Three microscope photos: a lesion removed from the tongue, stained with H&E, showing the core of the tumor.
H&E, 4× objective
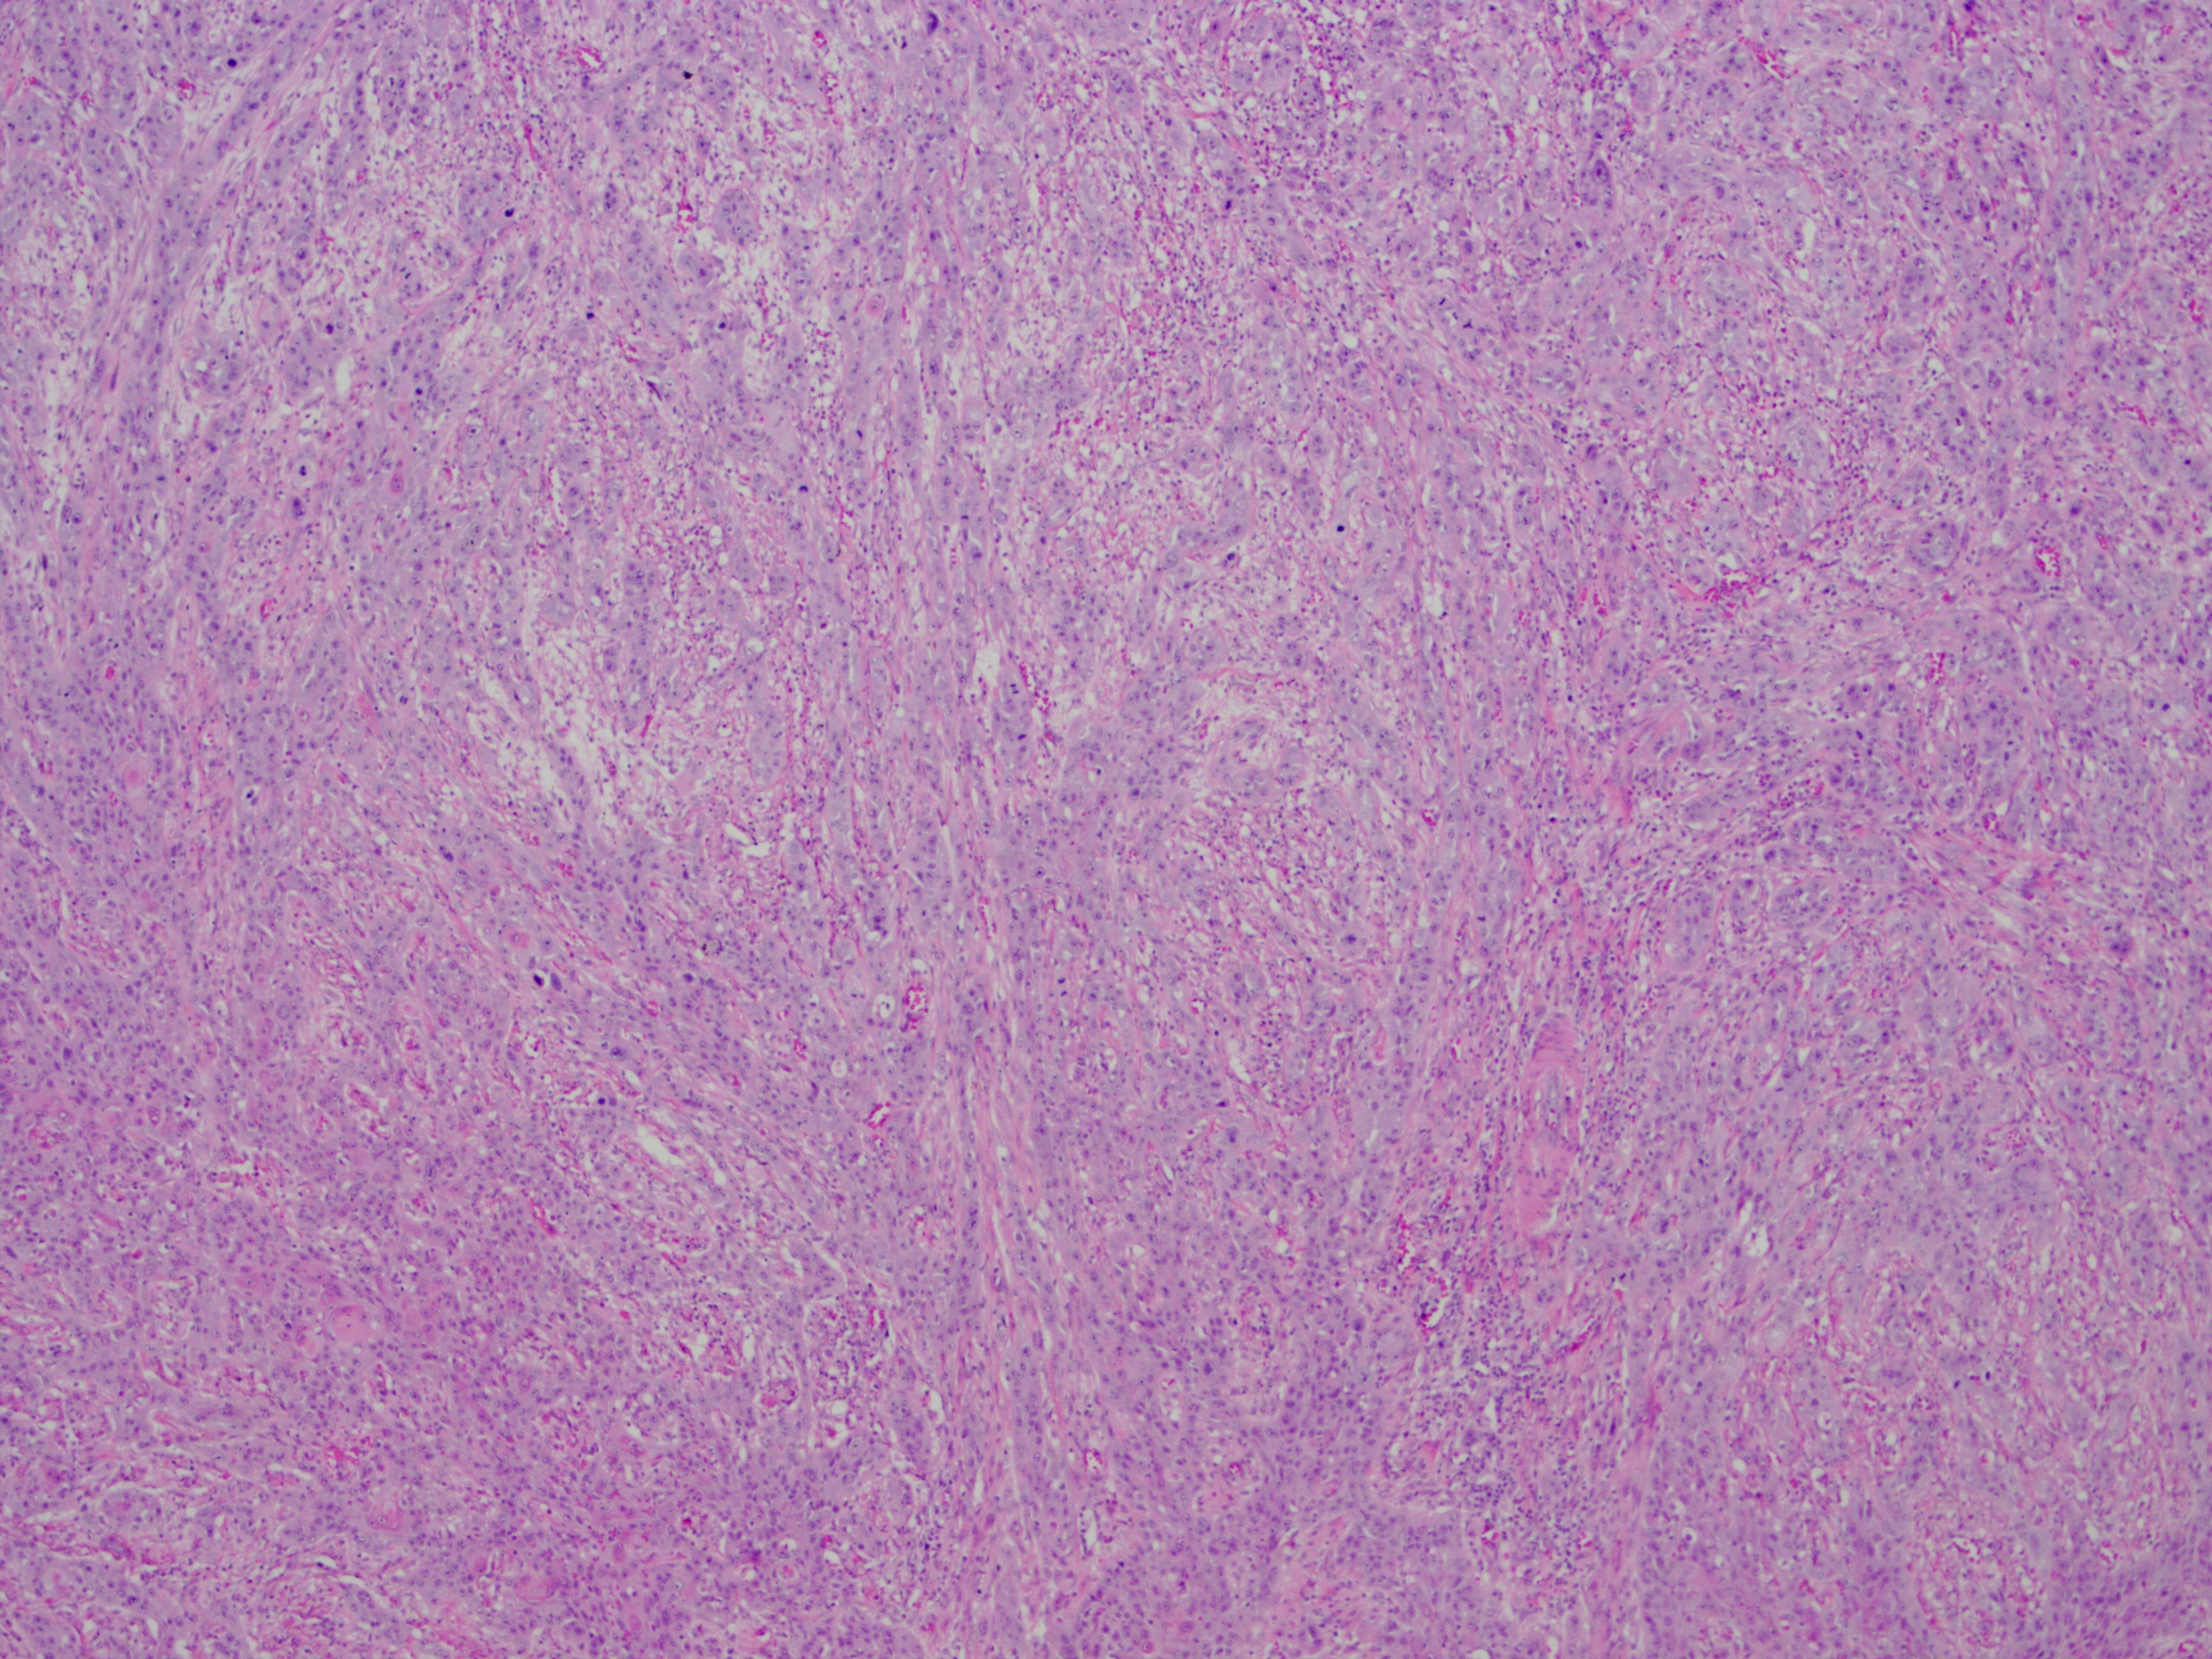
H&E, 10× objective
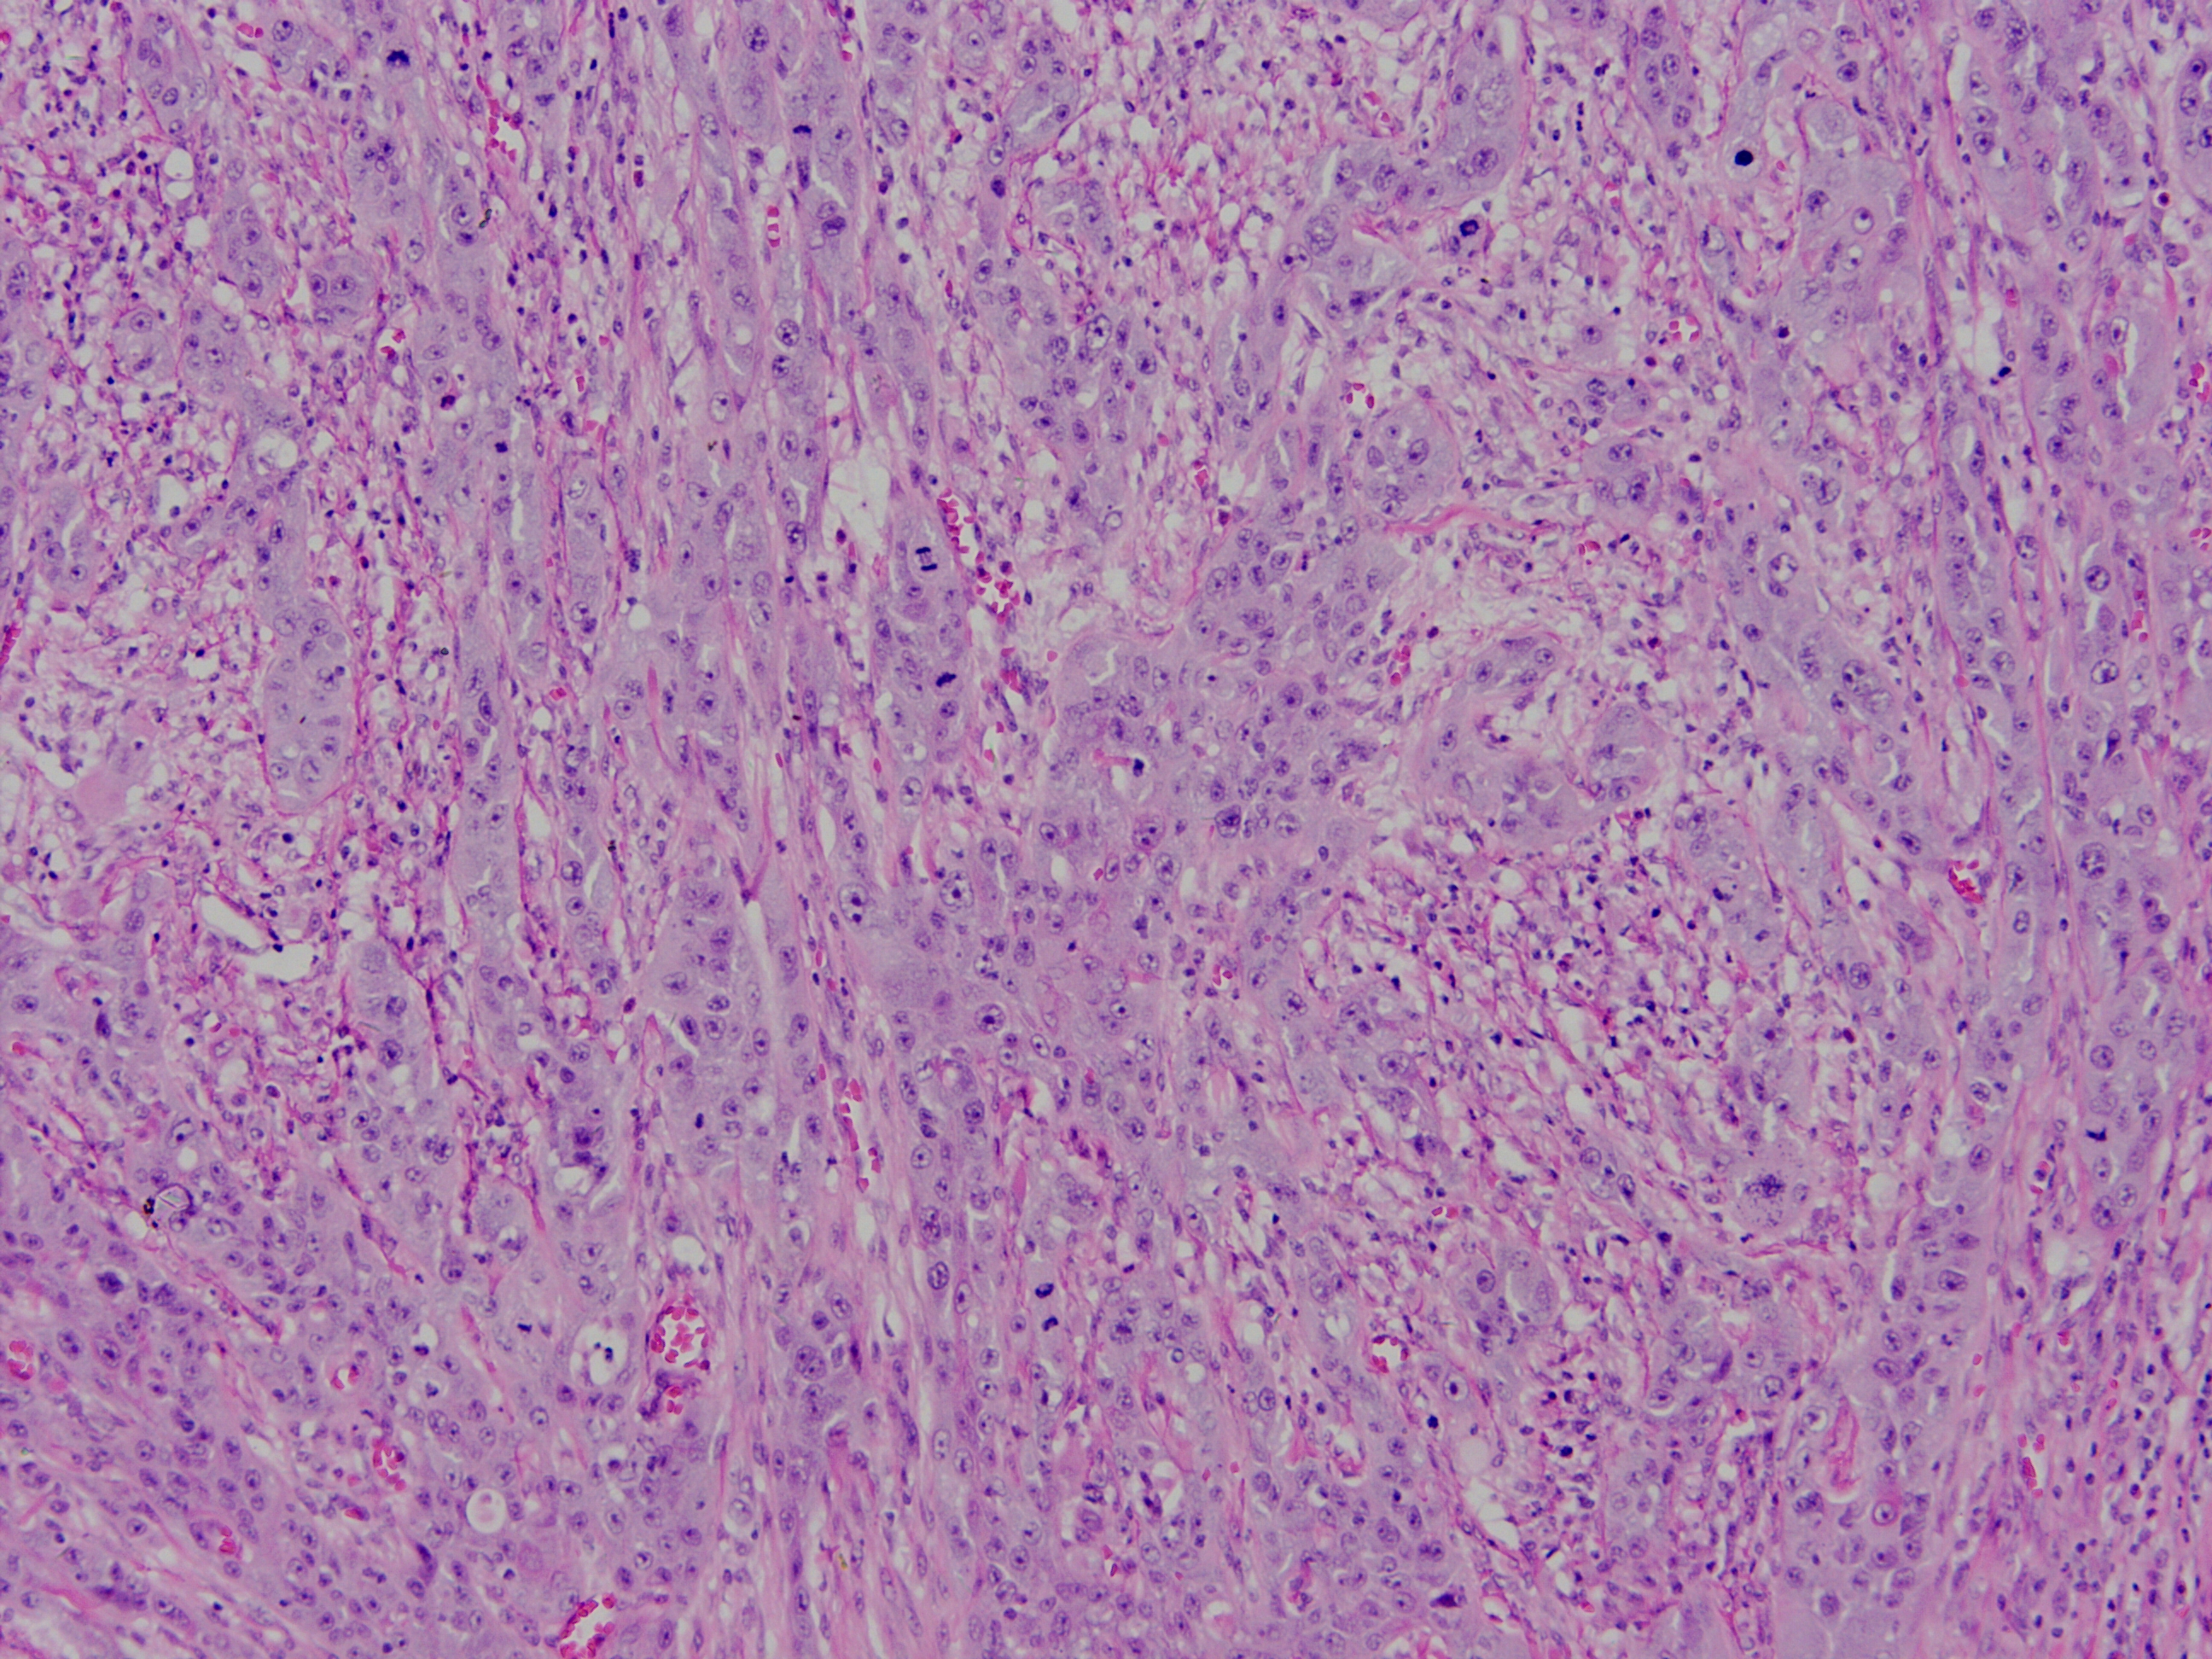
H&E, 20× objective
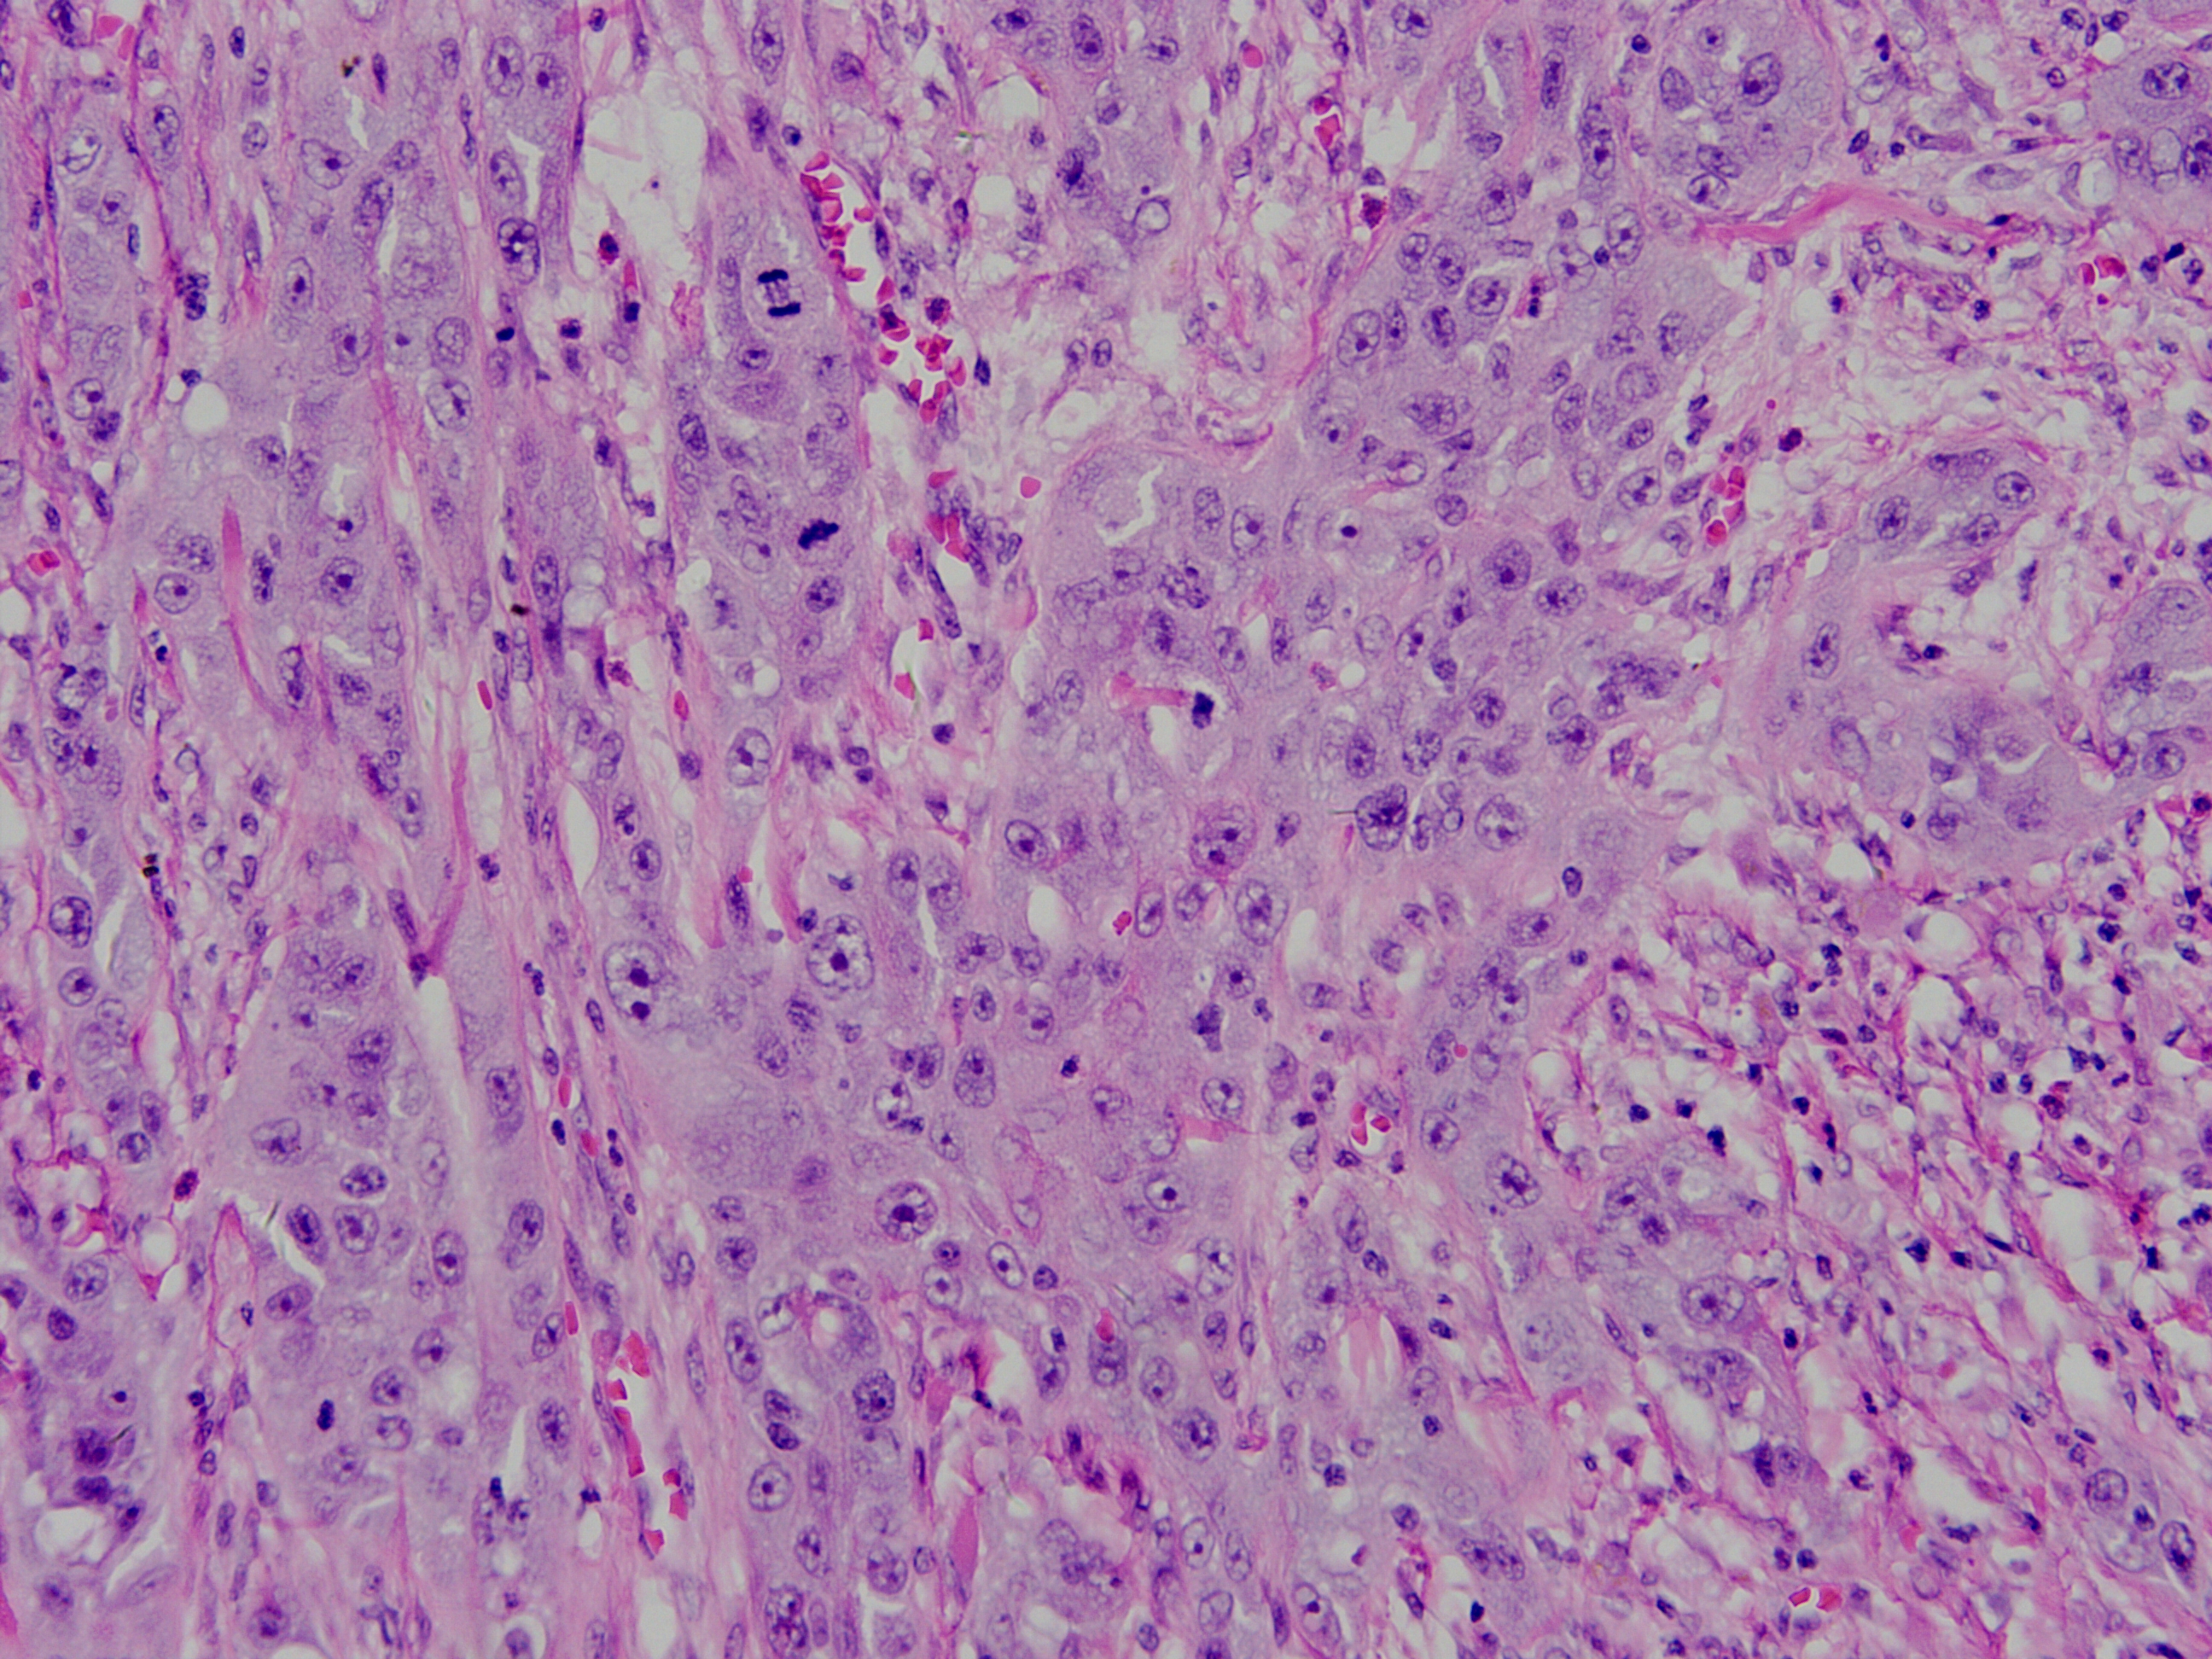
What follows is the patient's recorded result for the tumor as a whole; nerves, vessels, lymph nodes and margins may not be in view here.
Pathology gave a diagnosis of squamous cell carcinoma (SCC), poorly differentiated. Recorded findings include perineural invasion and regional lymph node metastasis. No evidence of intravascular tumor emboli is recorded. The record gives the resection margin as clear of tumor.